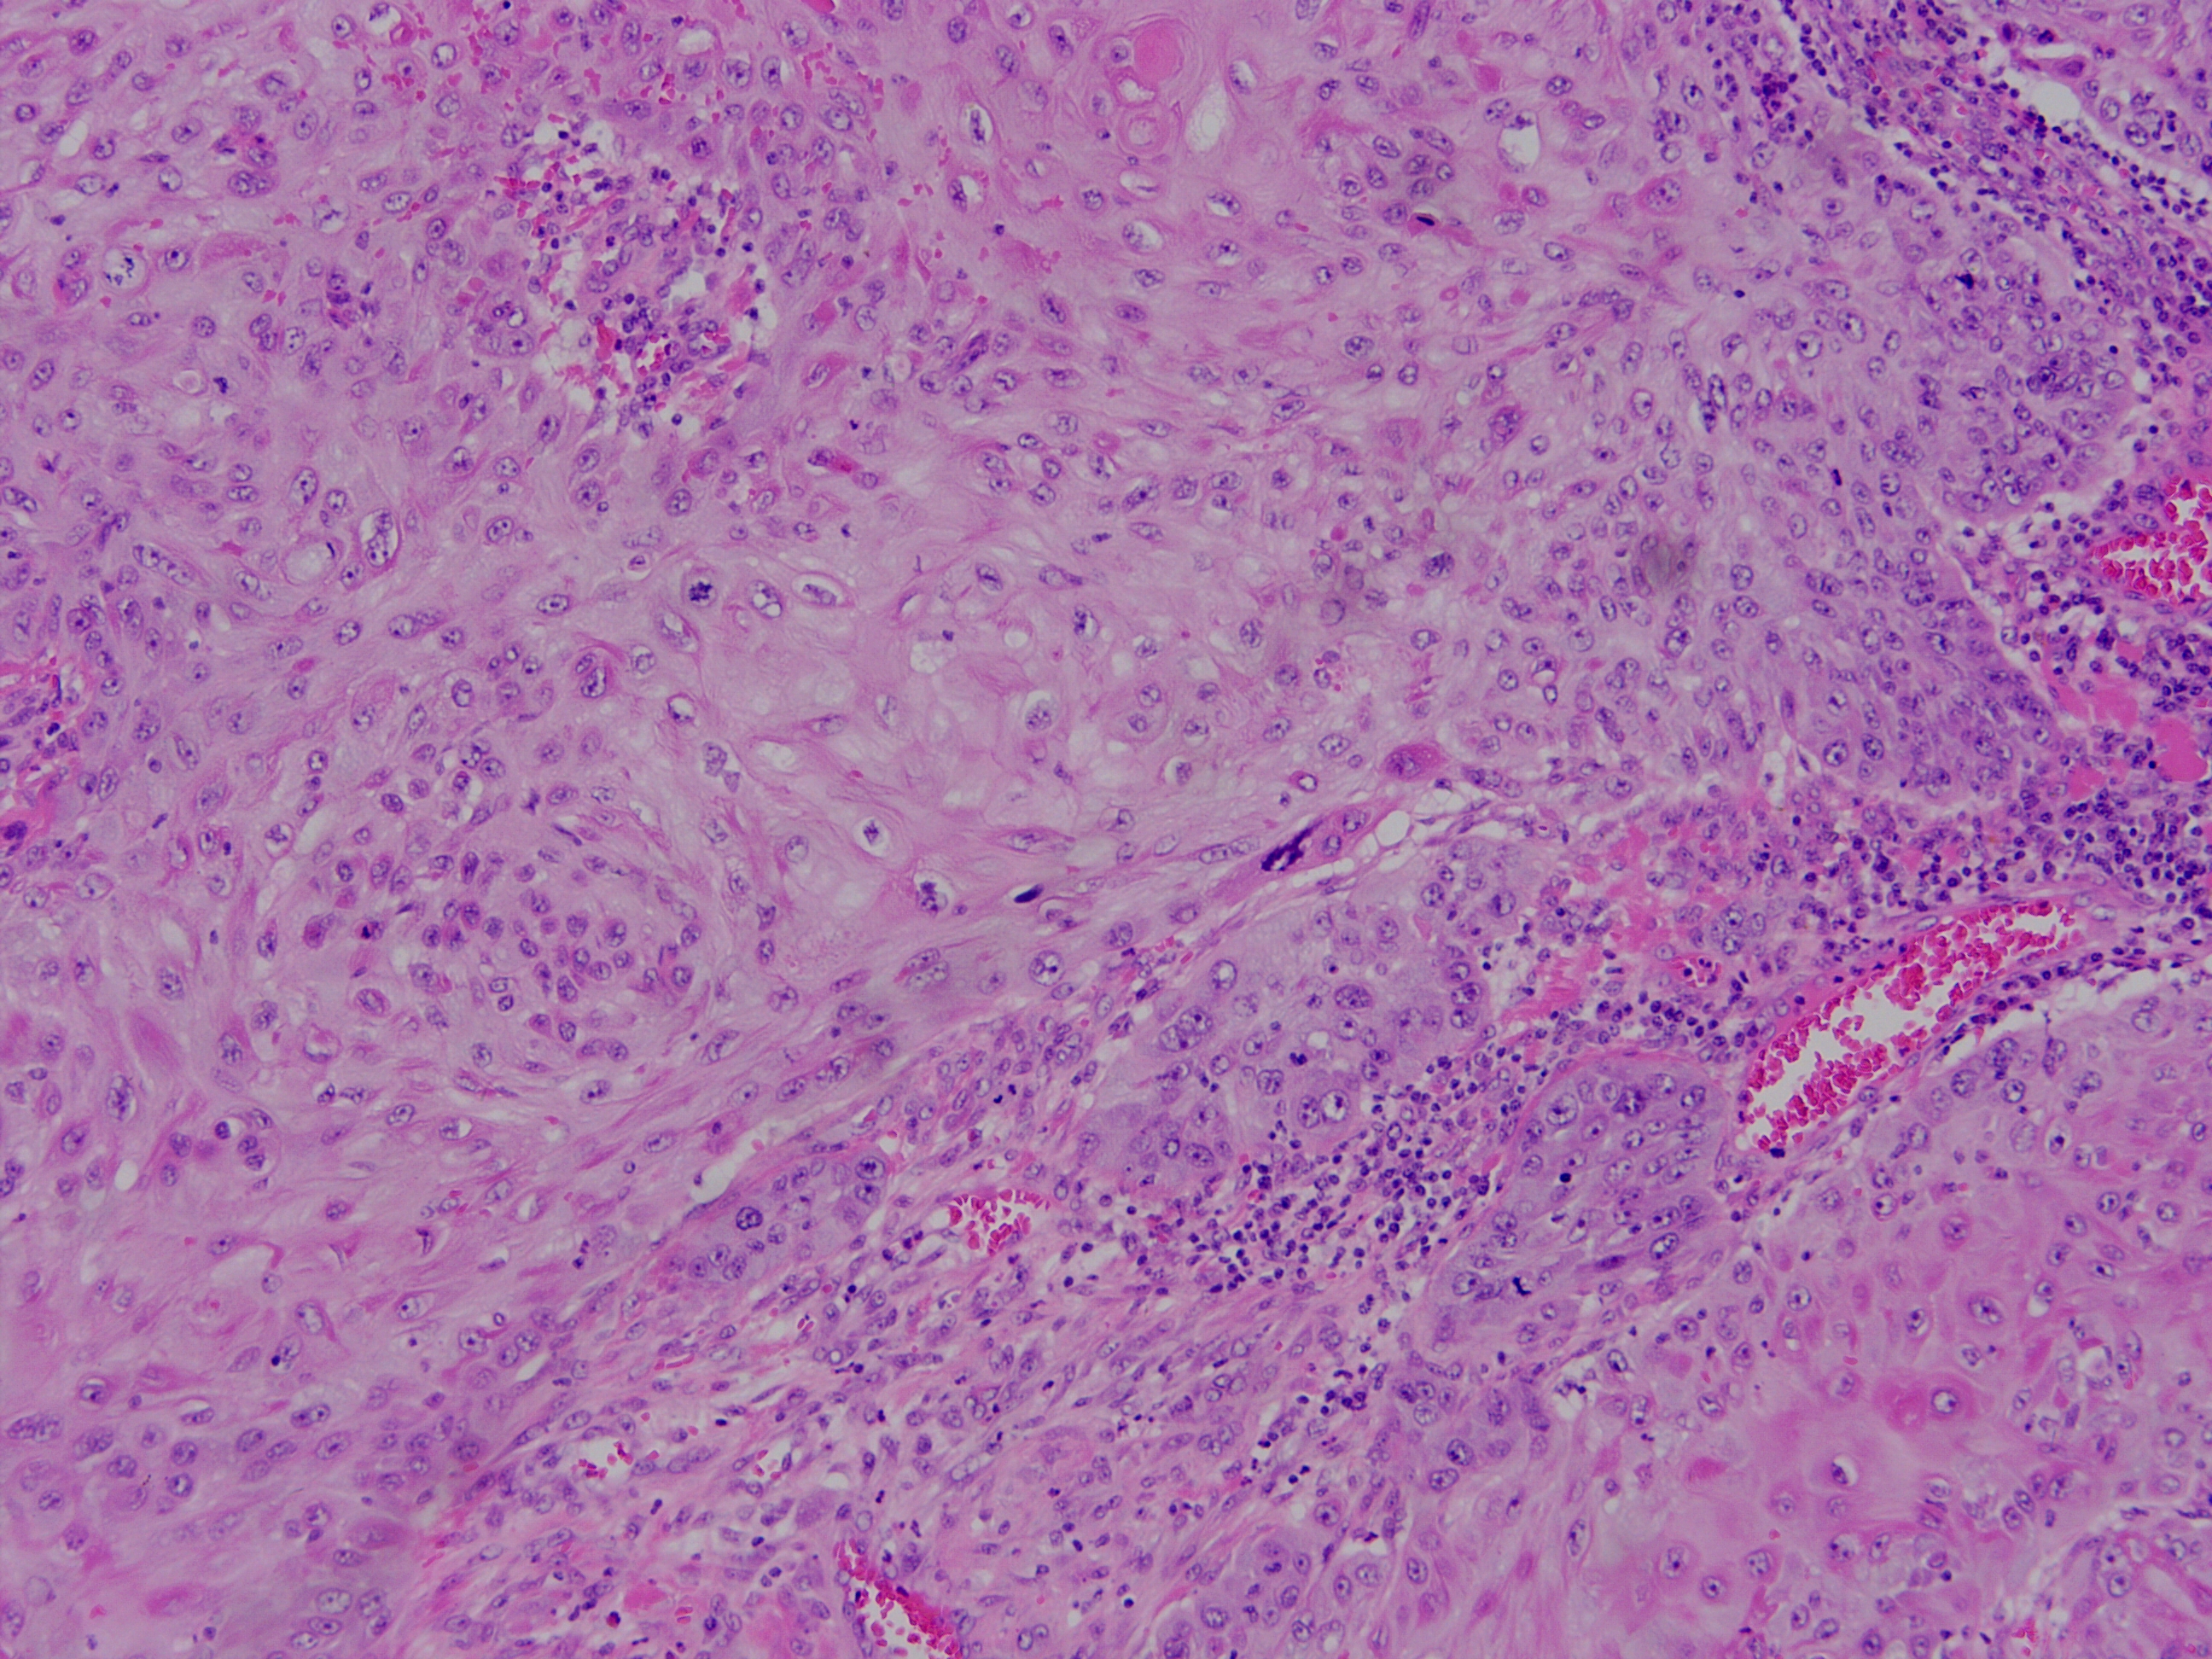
Figure 1. H&E, original magnification ×100.
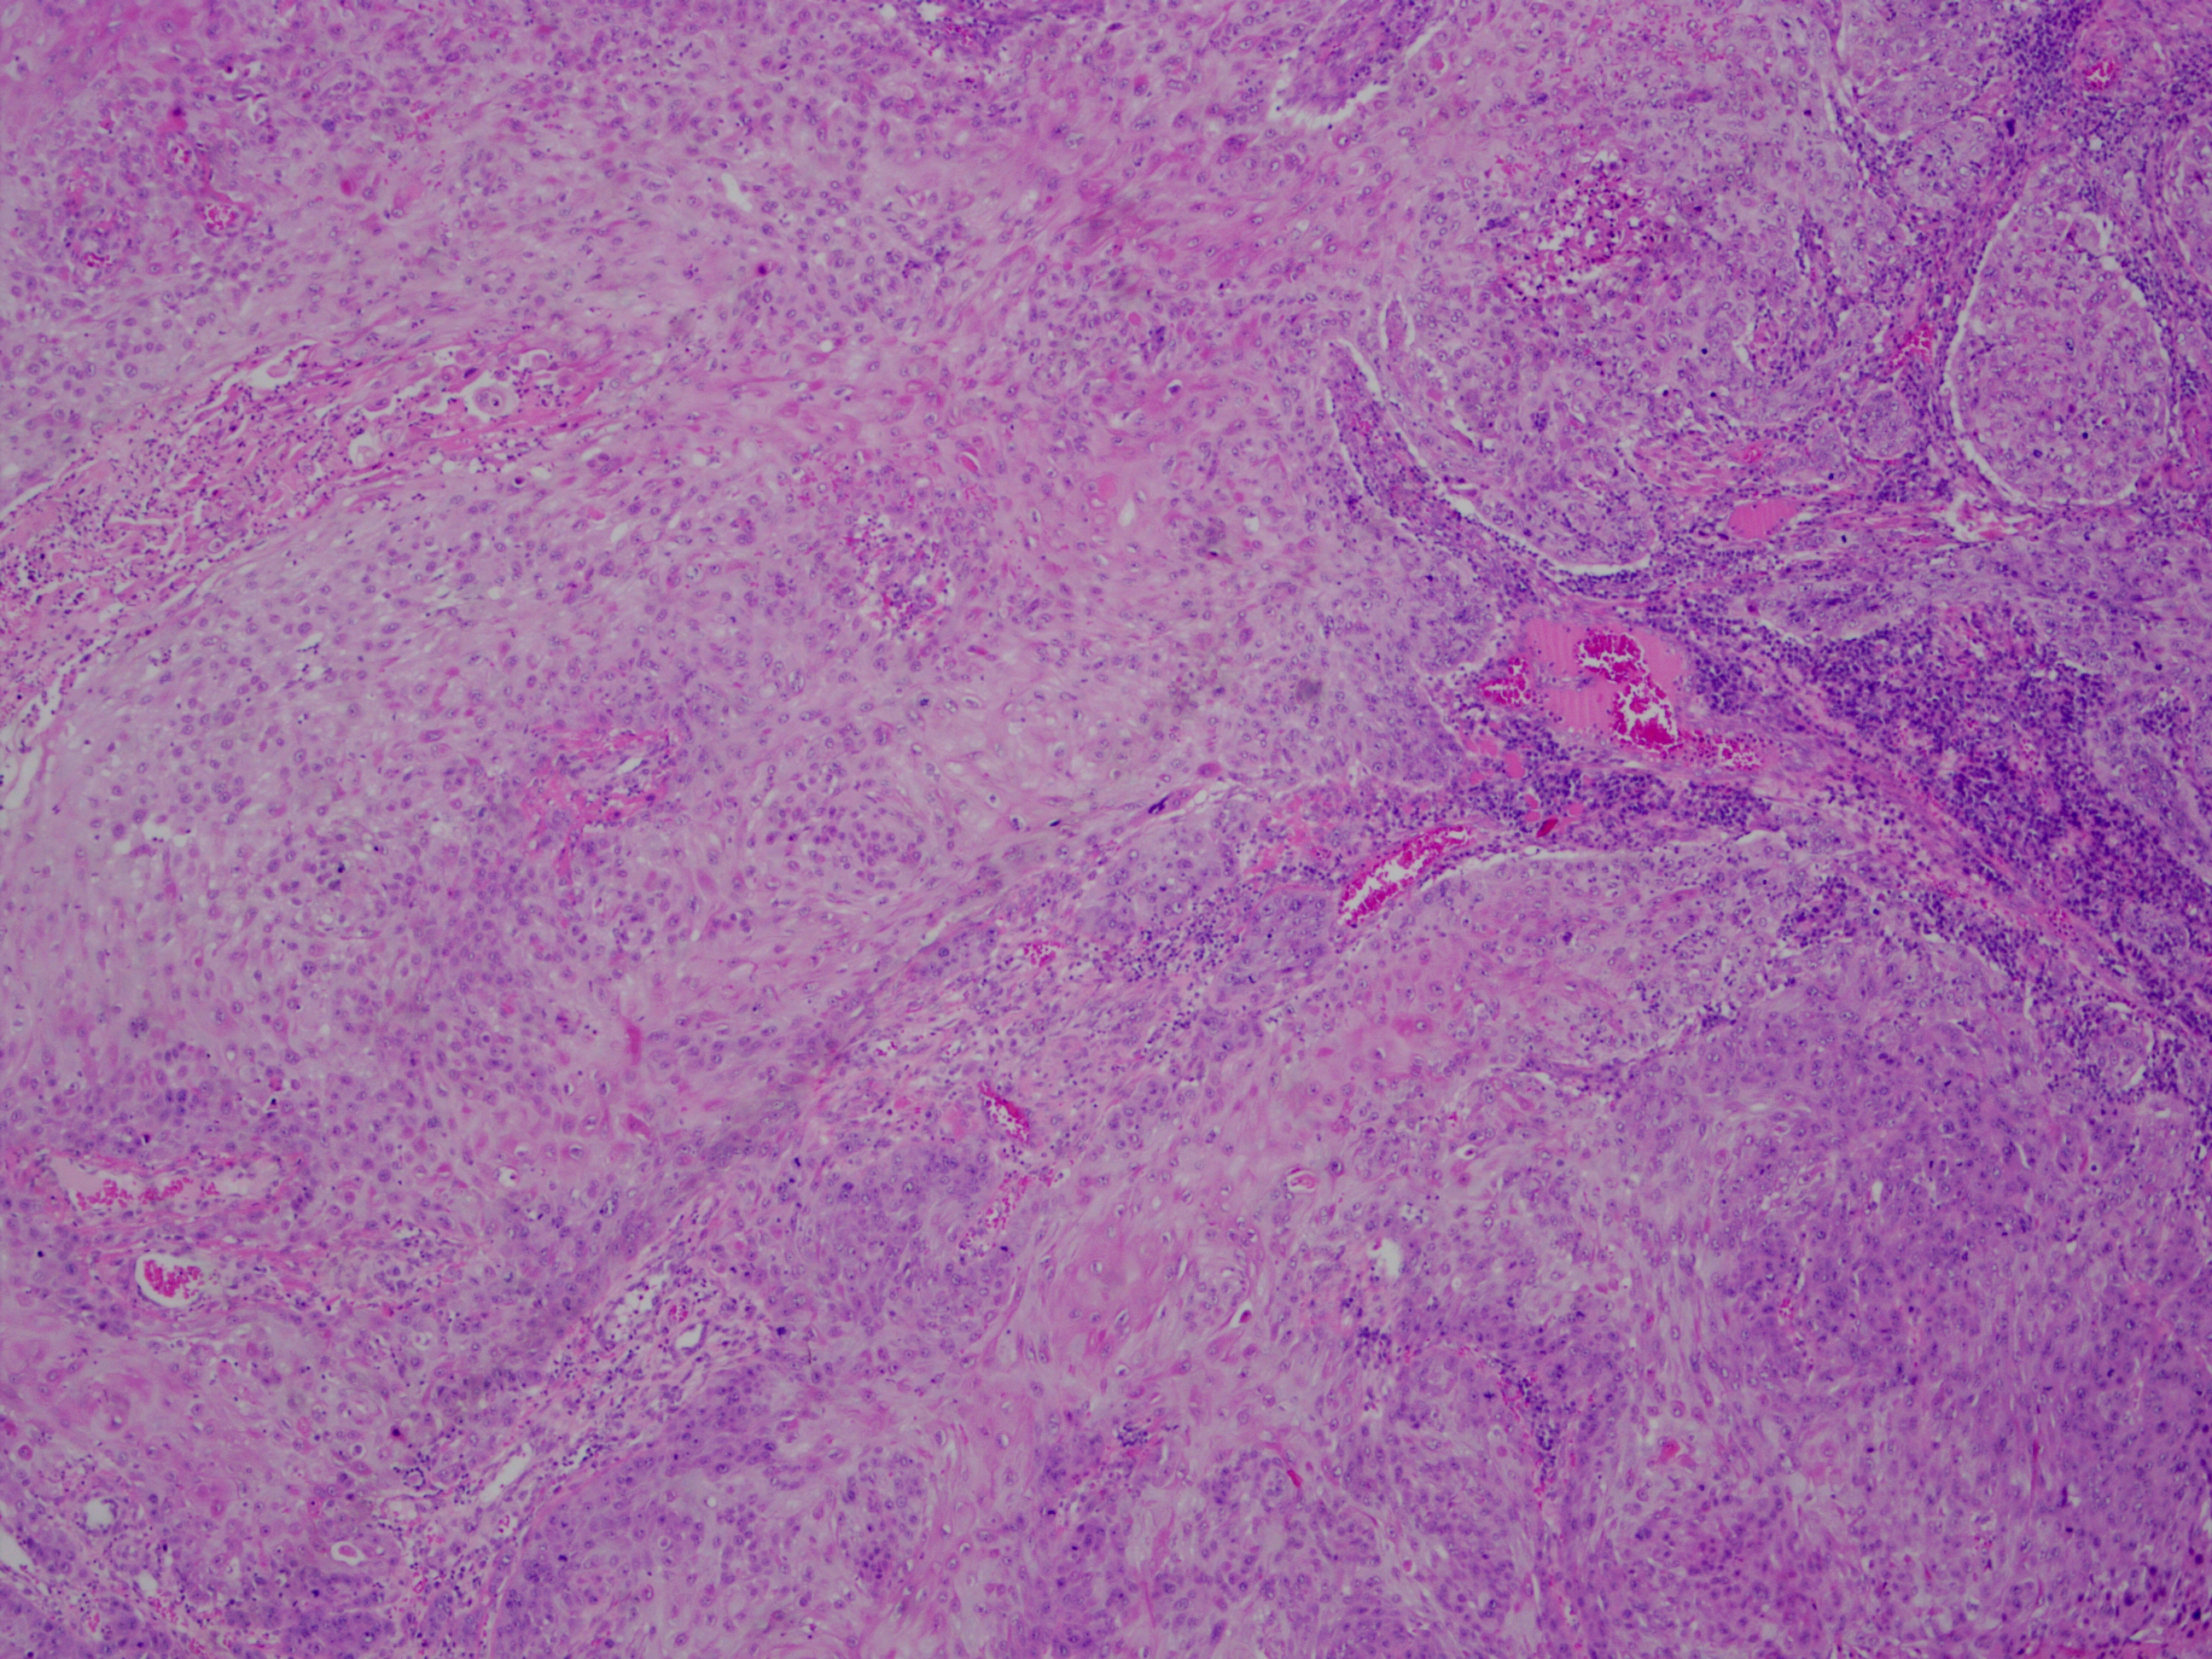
Figure 2. H&E, original magnification ×40.
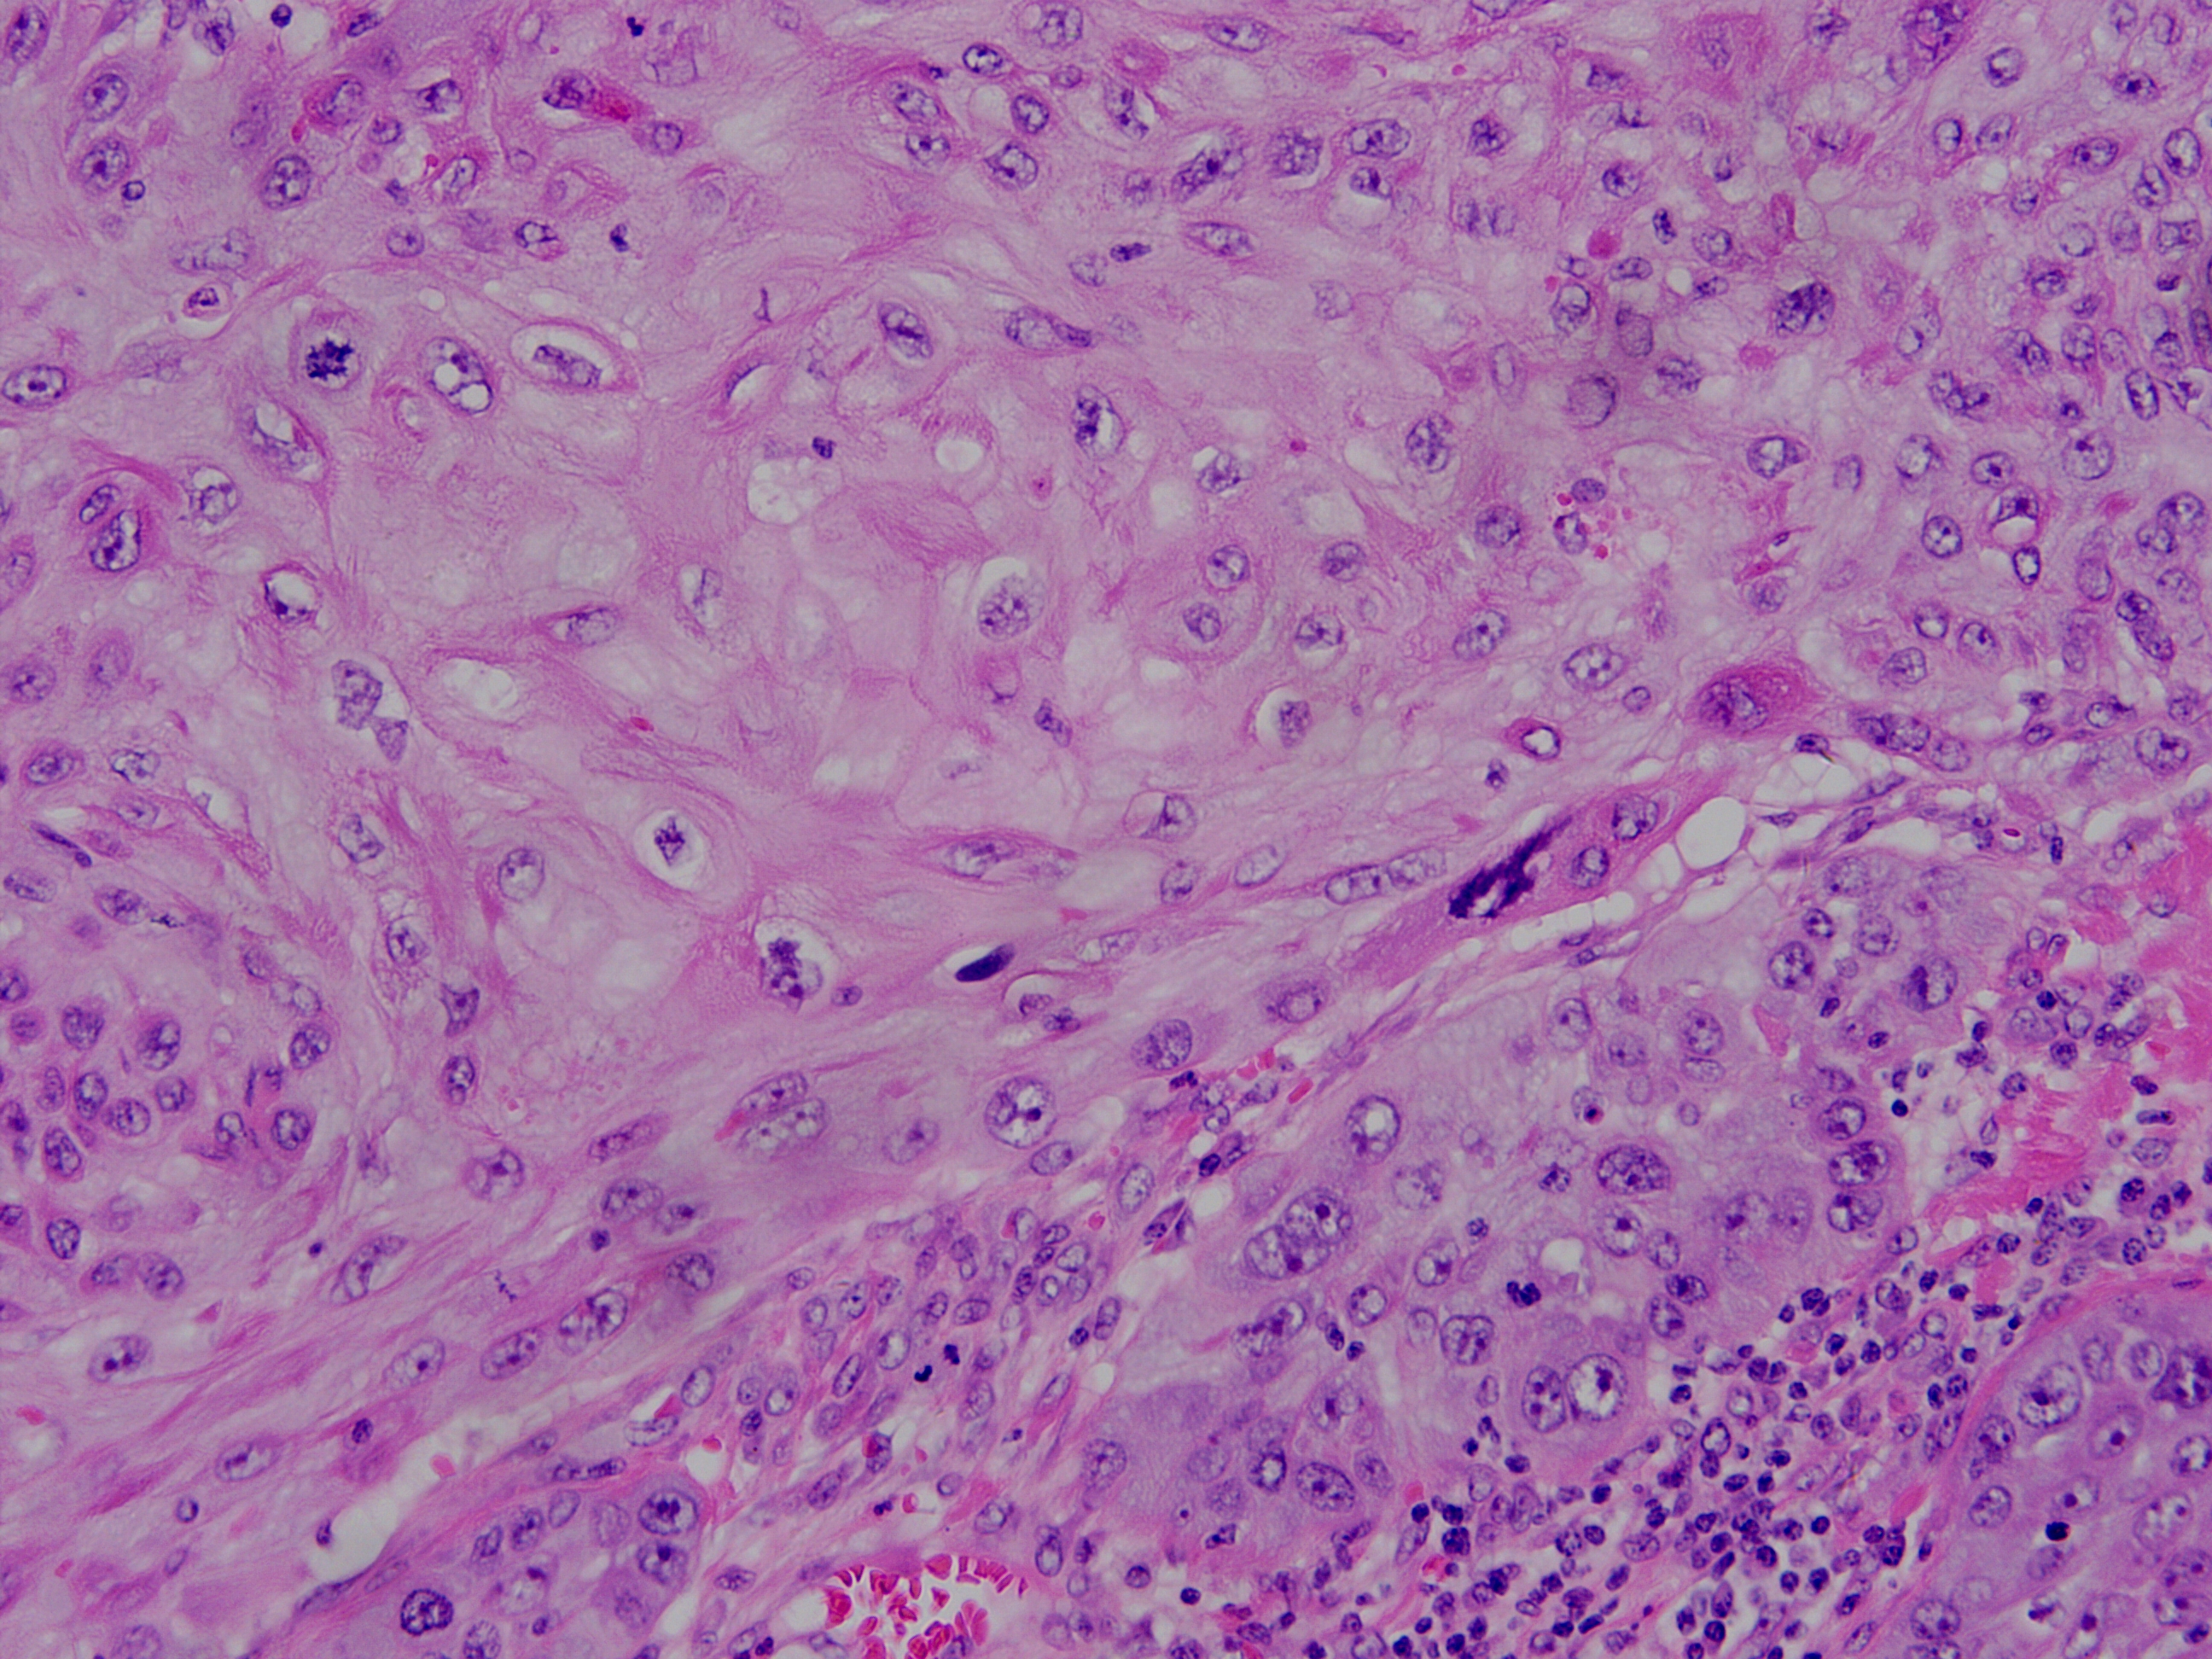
Figure 3. H&E, original magnification ×200.
Histology of a lesion of the tongue (H&E). The pathologist photographed the center of the lesion.
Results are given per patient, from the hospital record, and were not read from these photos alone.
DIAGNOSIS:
Oral squamous cell carcinoma, moderately differentiated.
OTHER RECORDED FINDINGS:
Recorded findings include perineural invasion (PNI) and regional lymph node metastasis. There is no record of vascular invasion. The resection margin was recorded as negative.